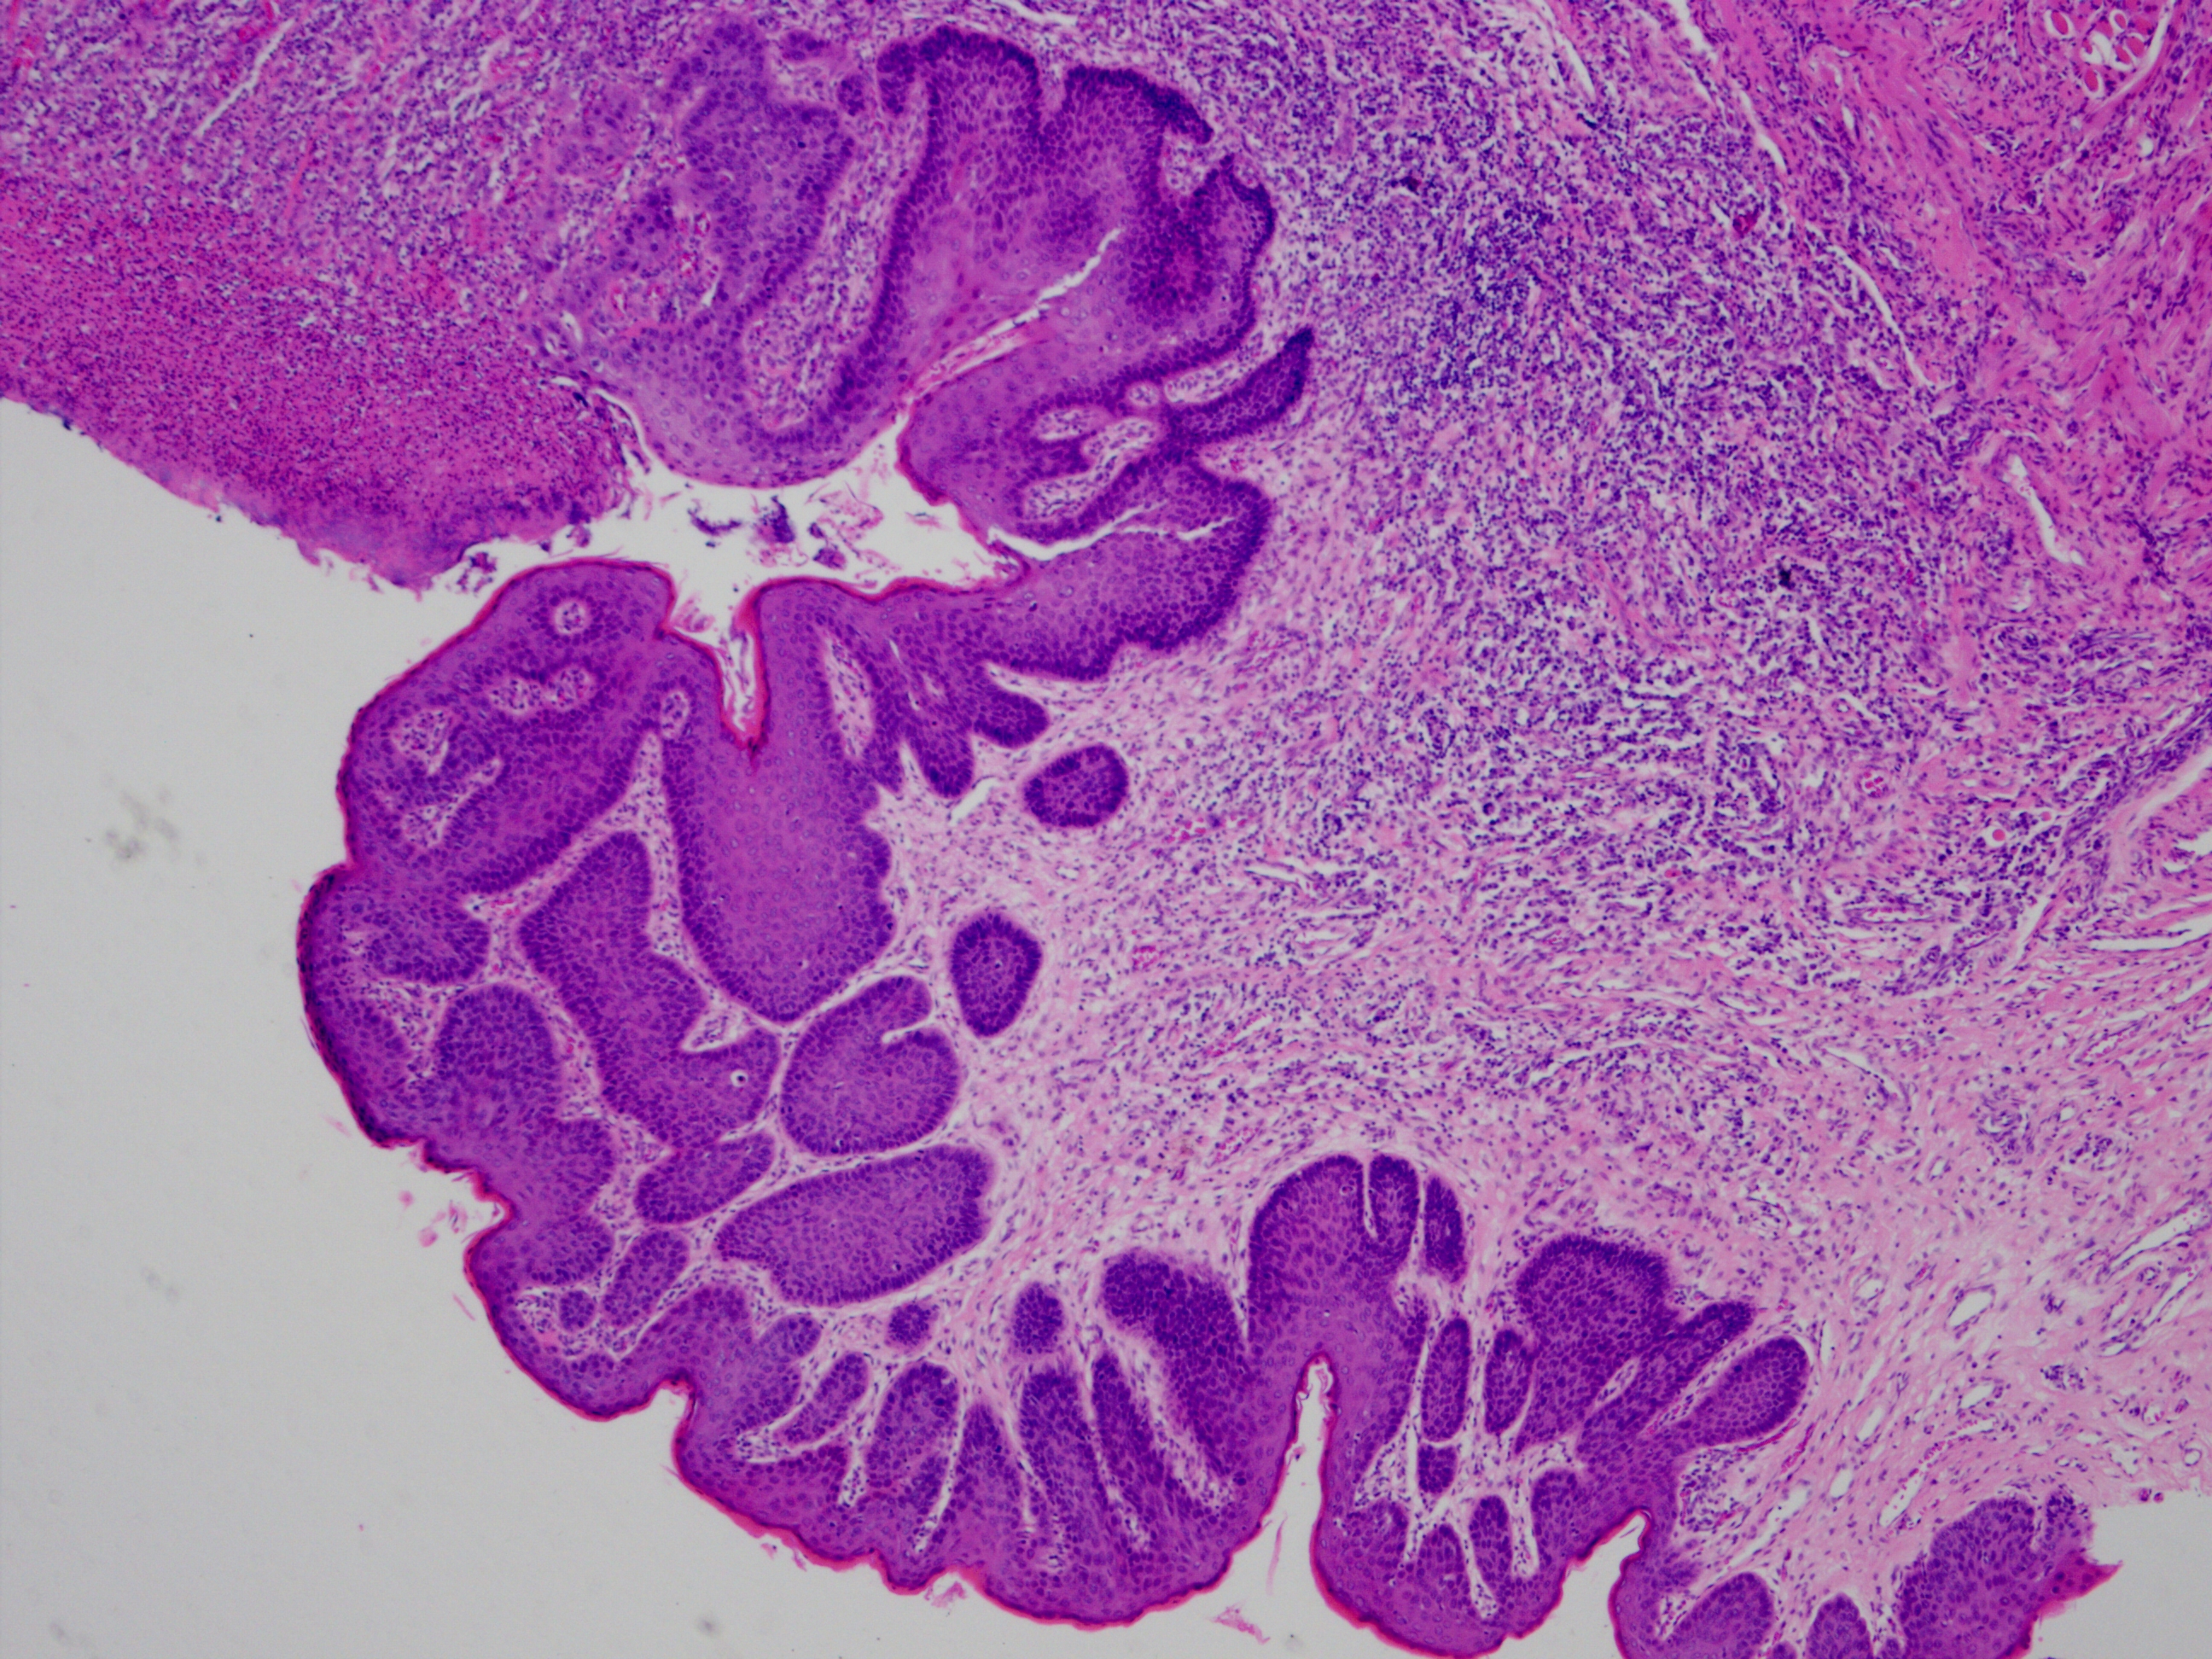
View 1: total magnification 40×.
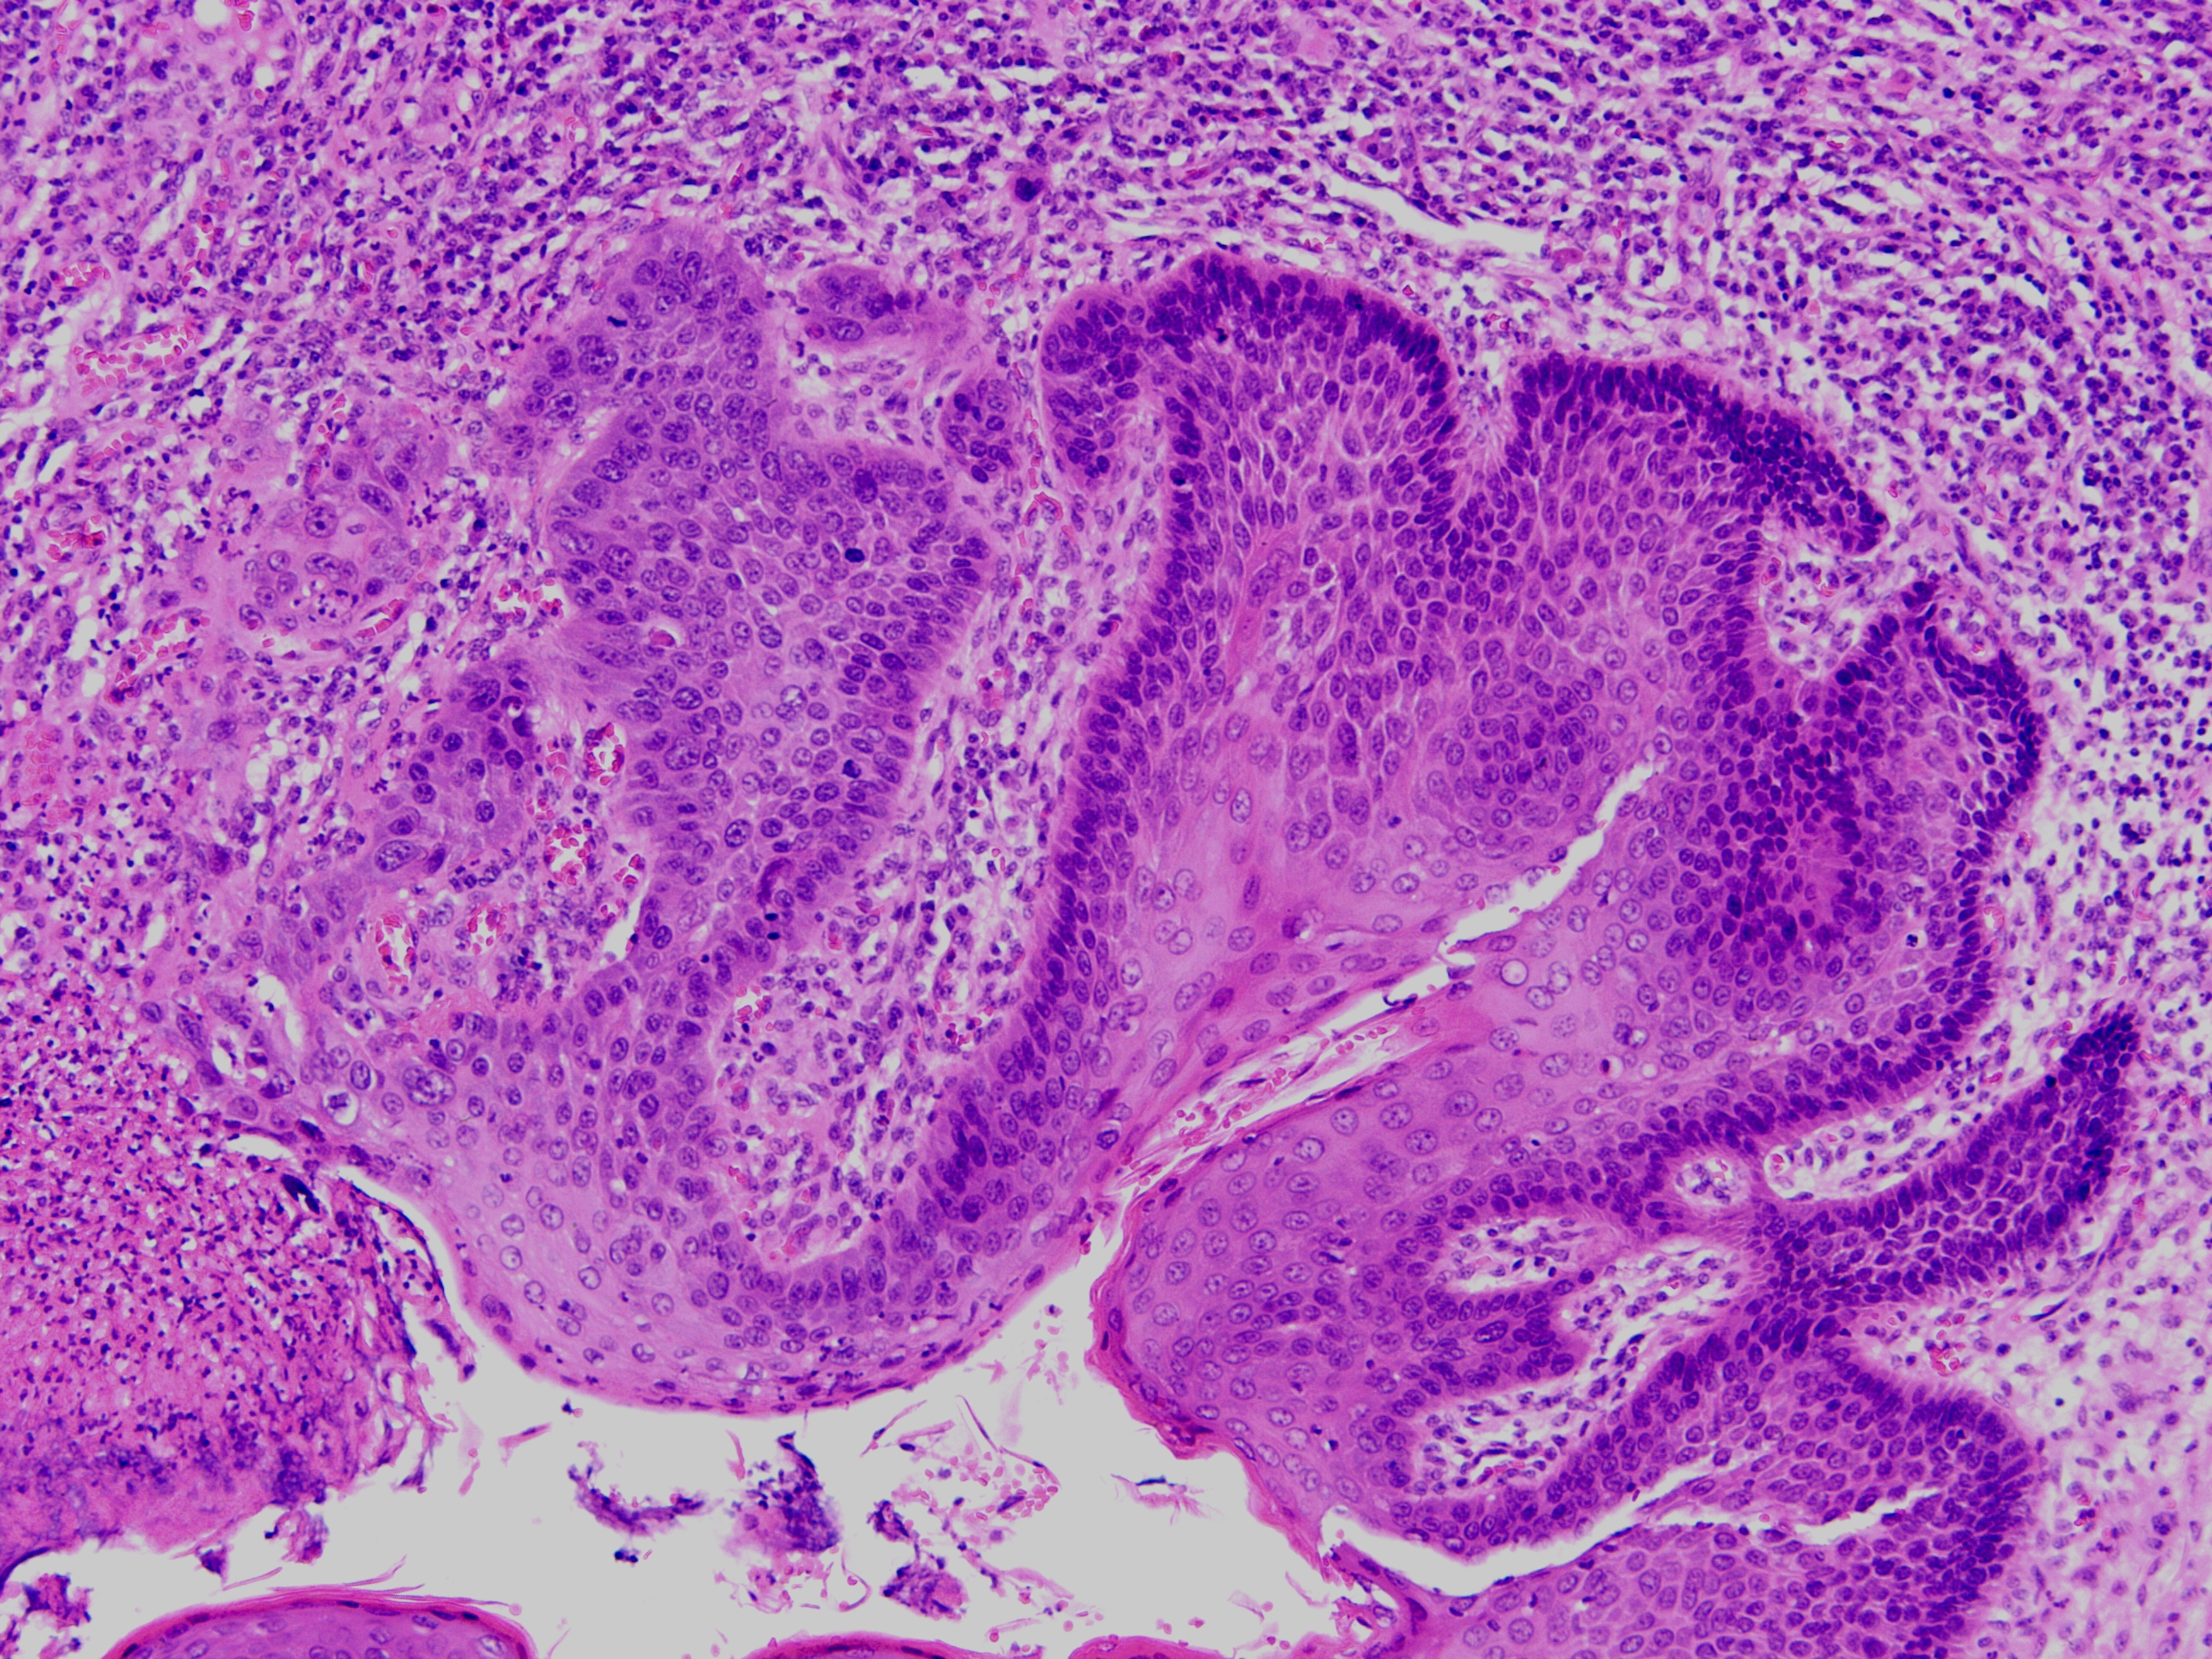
View 2: total magnification 100×.
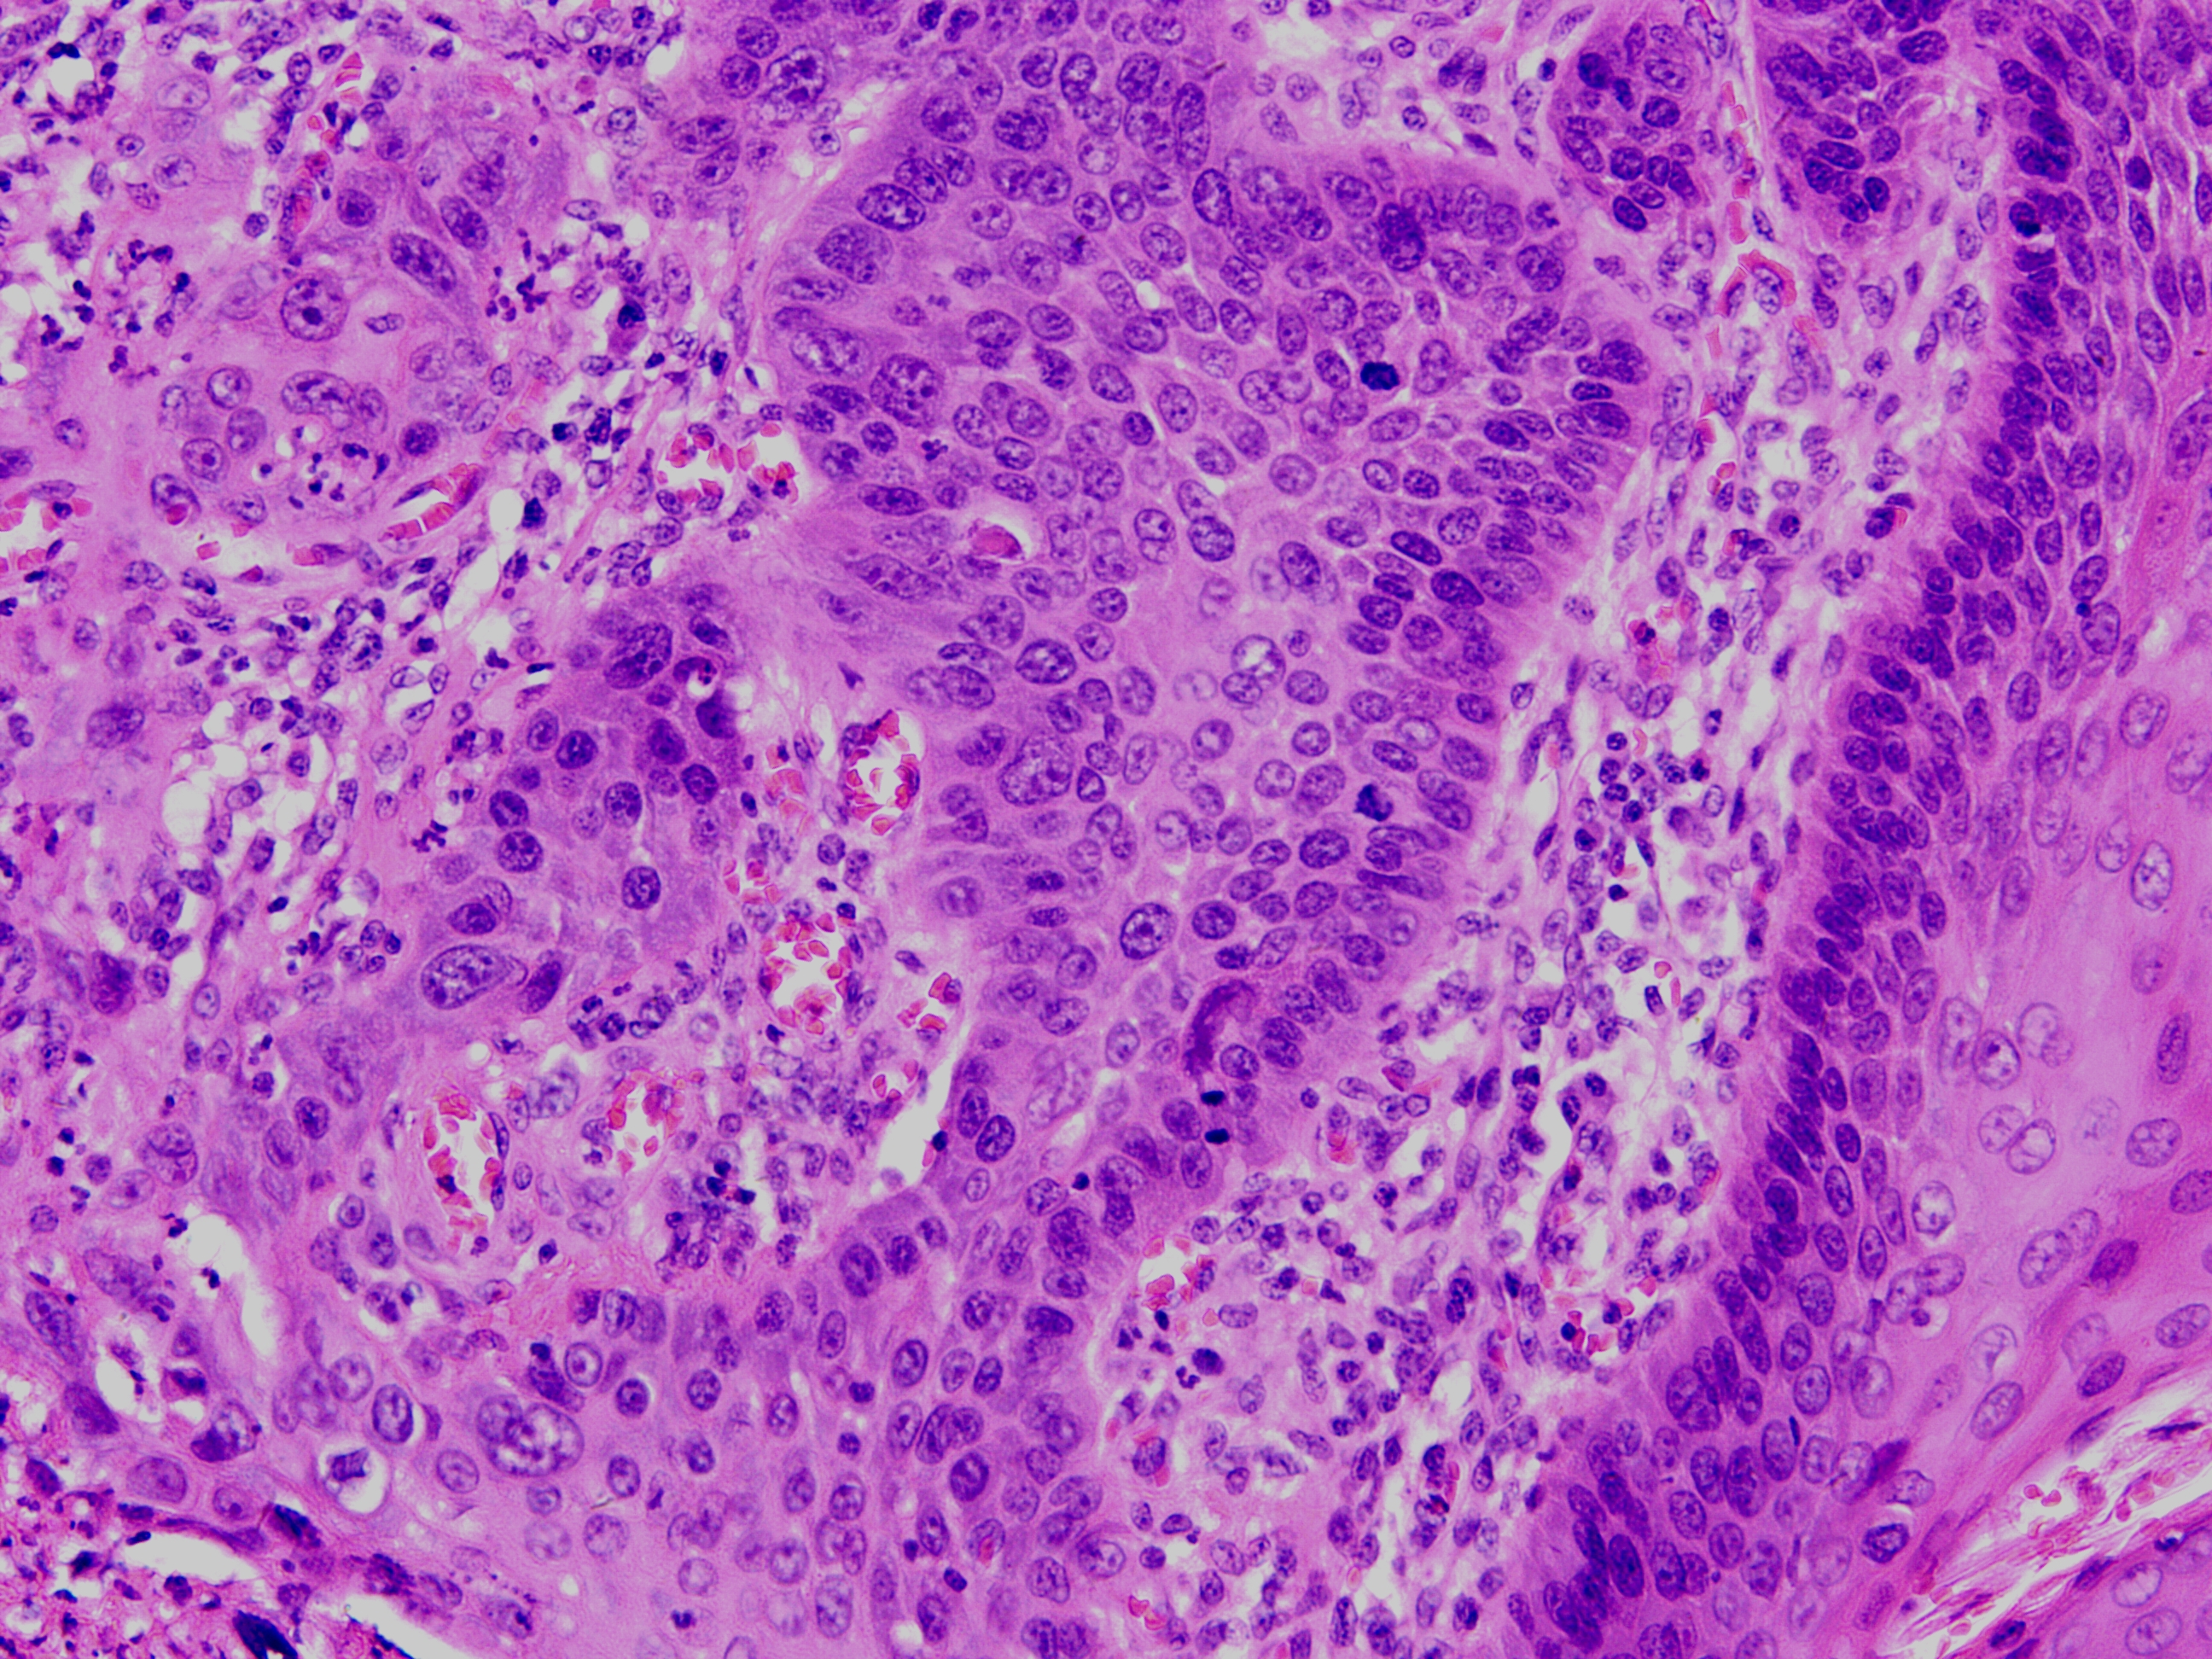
View 3: total magnification 200×.
Three views of one area: a lesion removed from the tongue, stained with H&E, showing the center of the lesion.
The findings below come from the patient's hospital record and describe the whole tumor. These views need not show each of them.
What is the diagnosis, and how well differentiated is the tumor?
Squamous cell carcinoma (SCC), well differentiated.
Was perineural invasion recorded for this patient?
No, none was recorded.
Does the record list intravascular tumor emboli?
No.
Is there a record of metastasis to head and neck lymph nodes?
No.
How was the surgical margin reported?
Clear of tumor.